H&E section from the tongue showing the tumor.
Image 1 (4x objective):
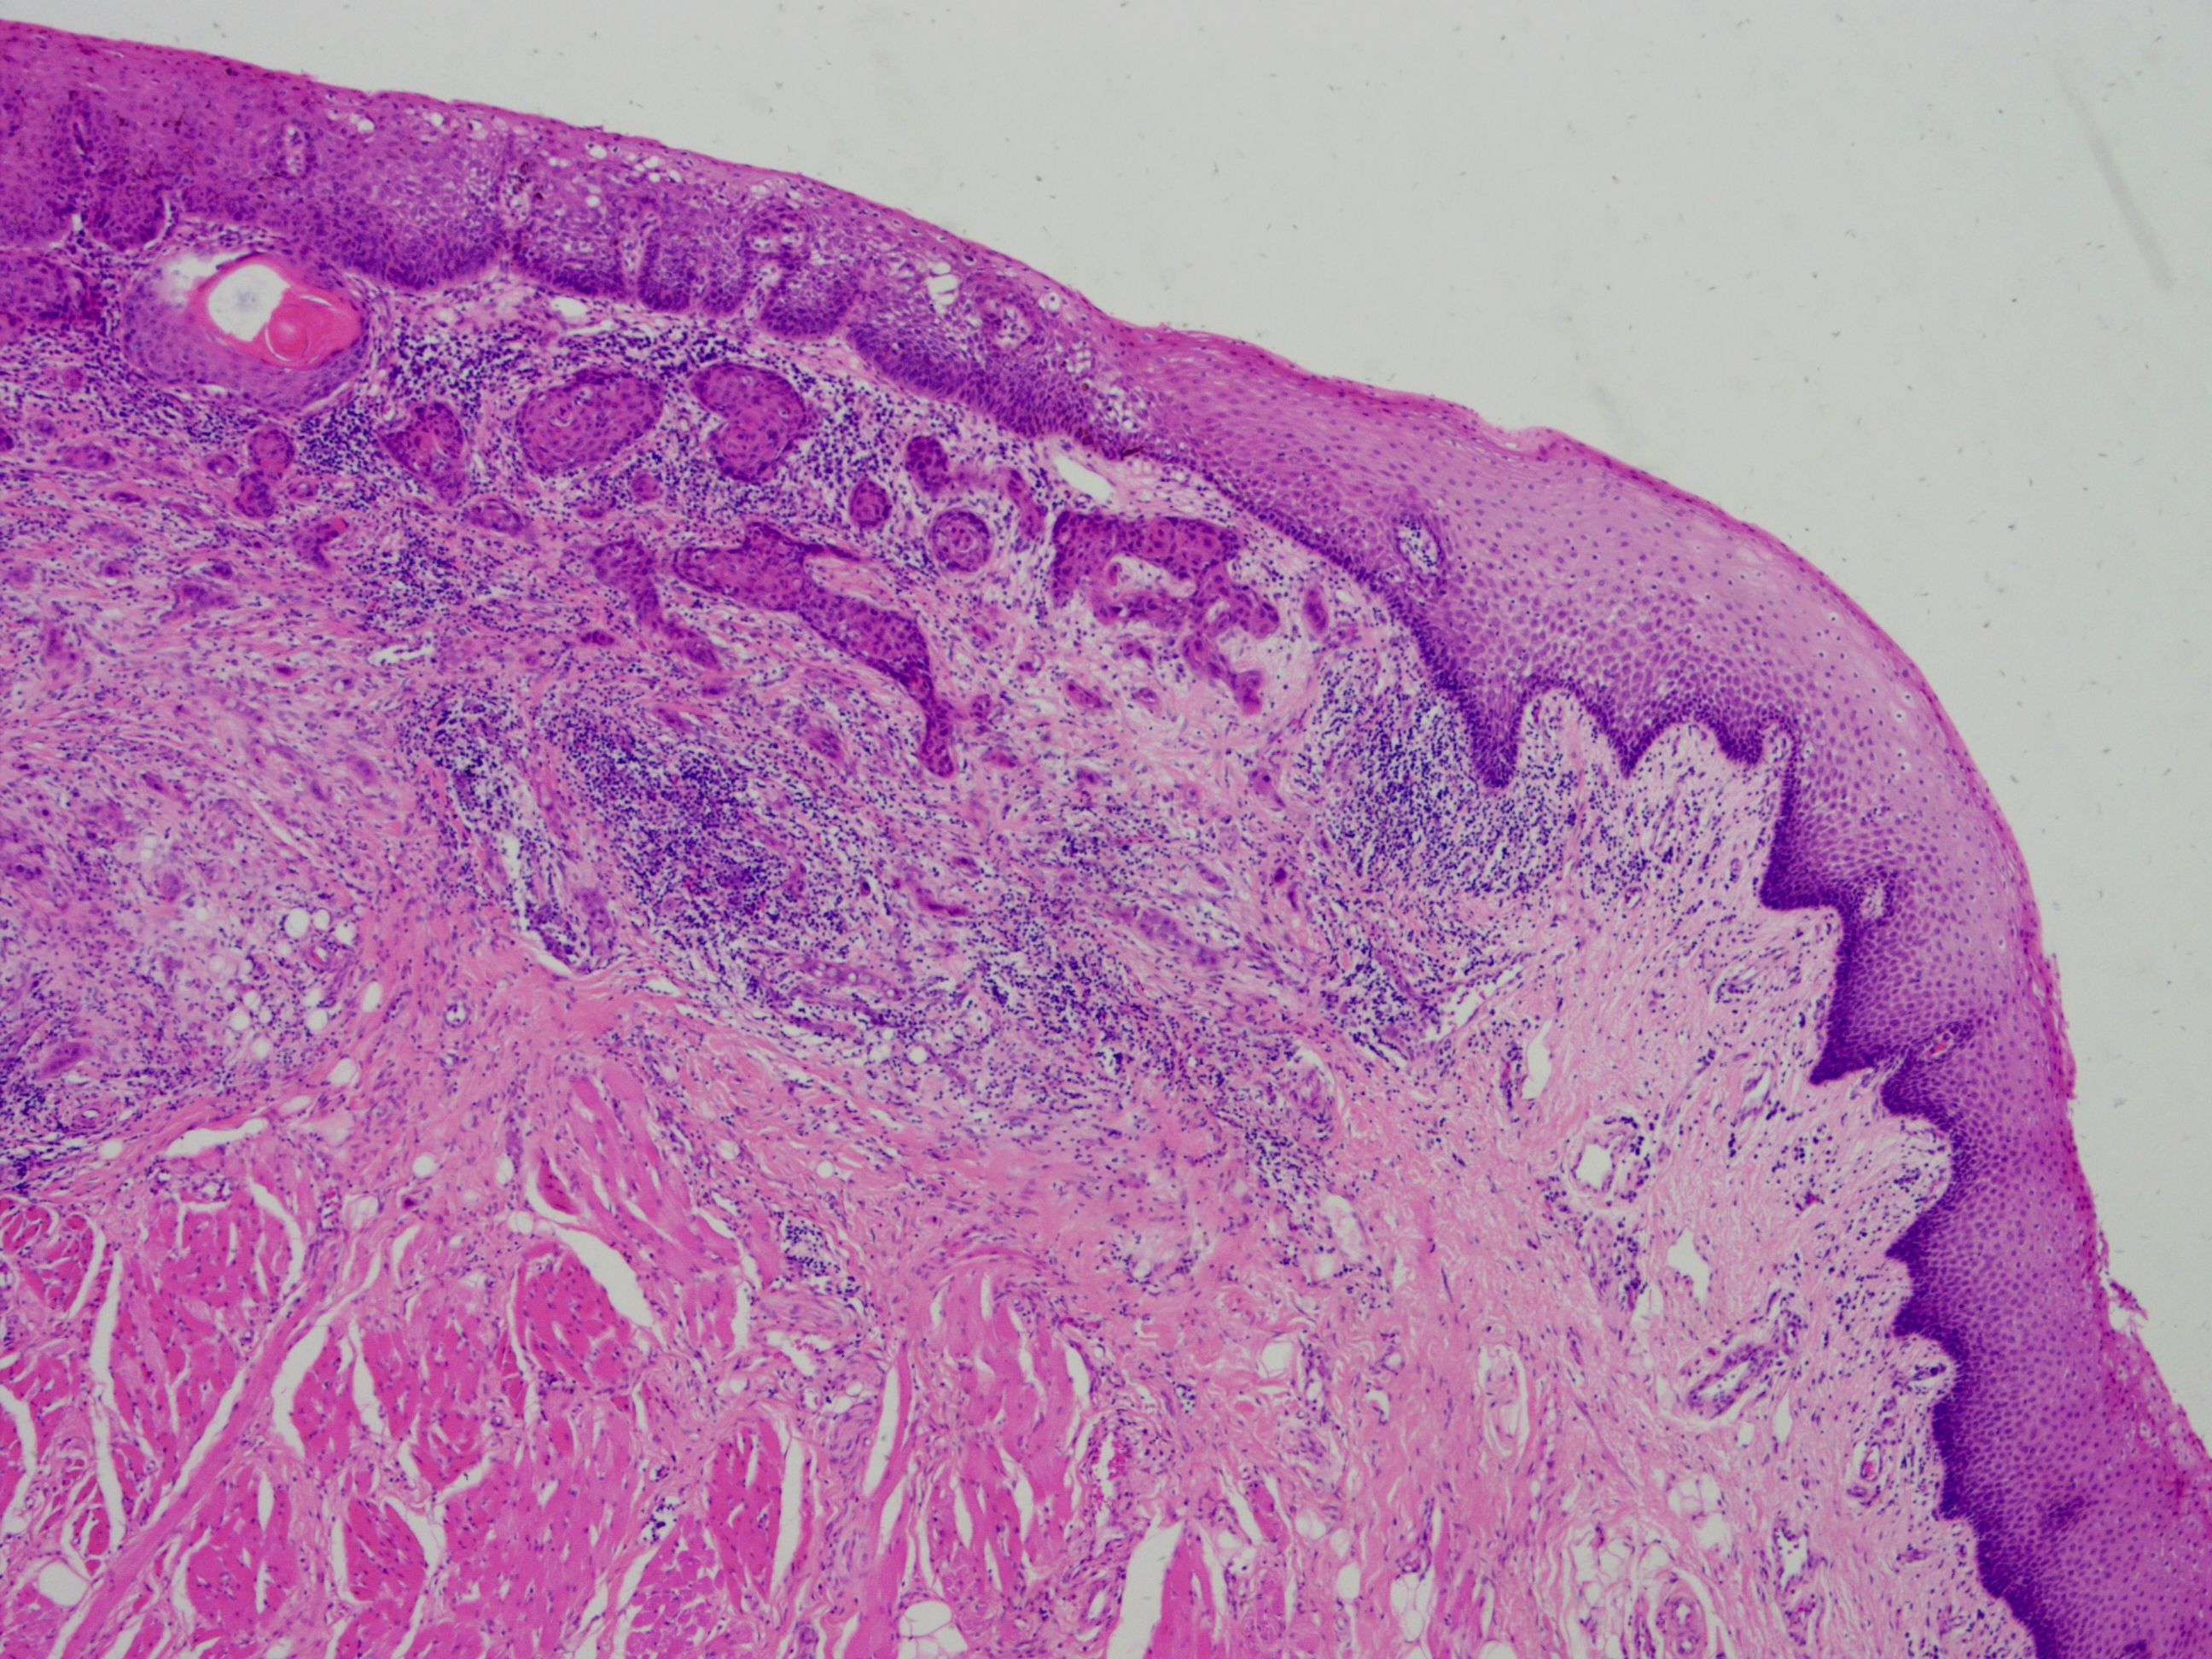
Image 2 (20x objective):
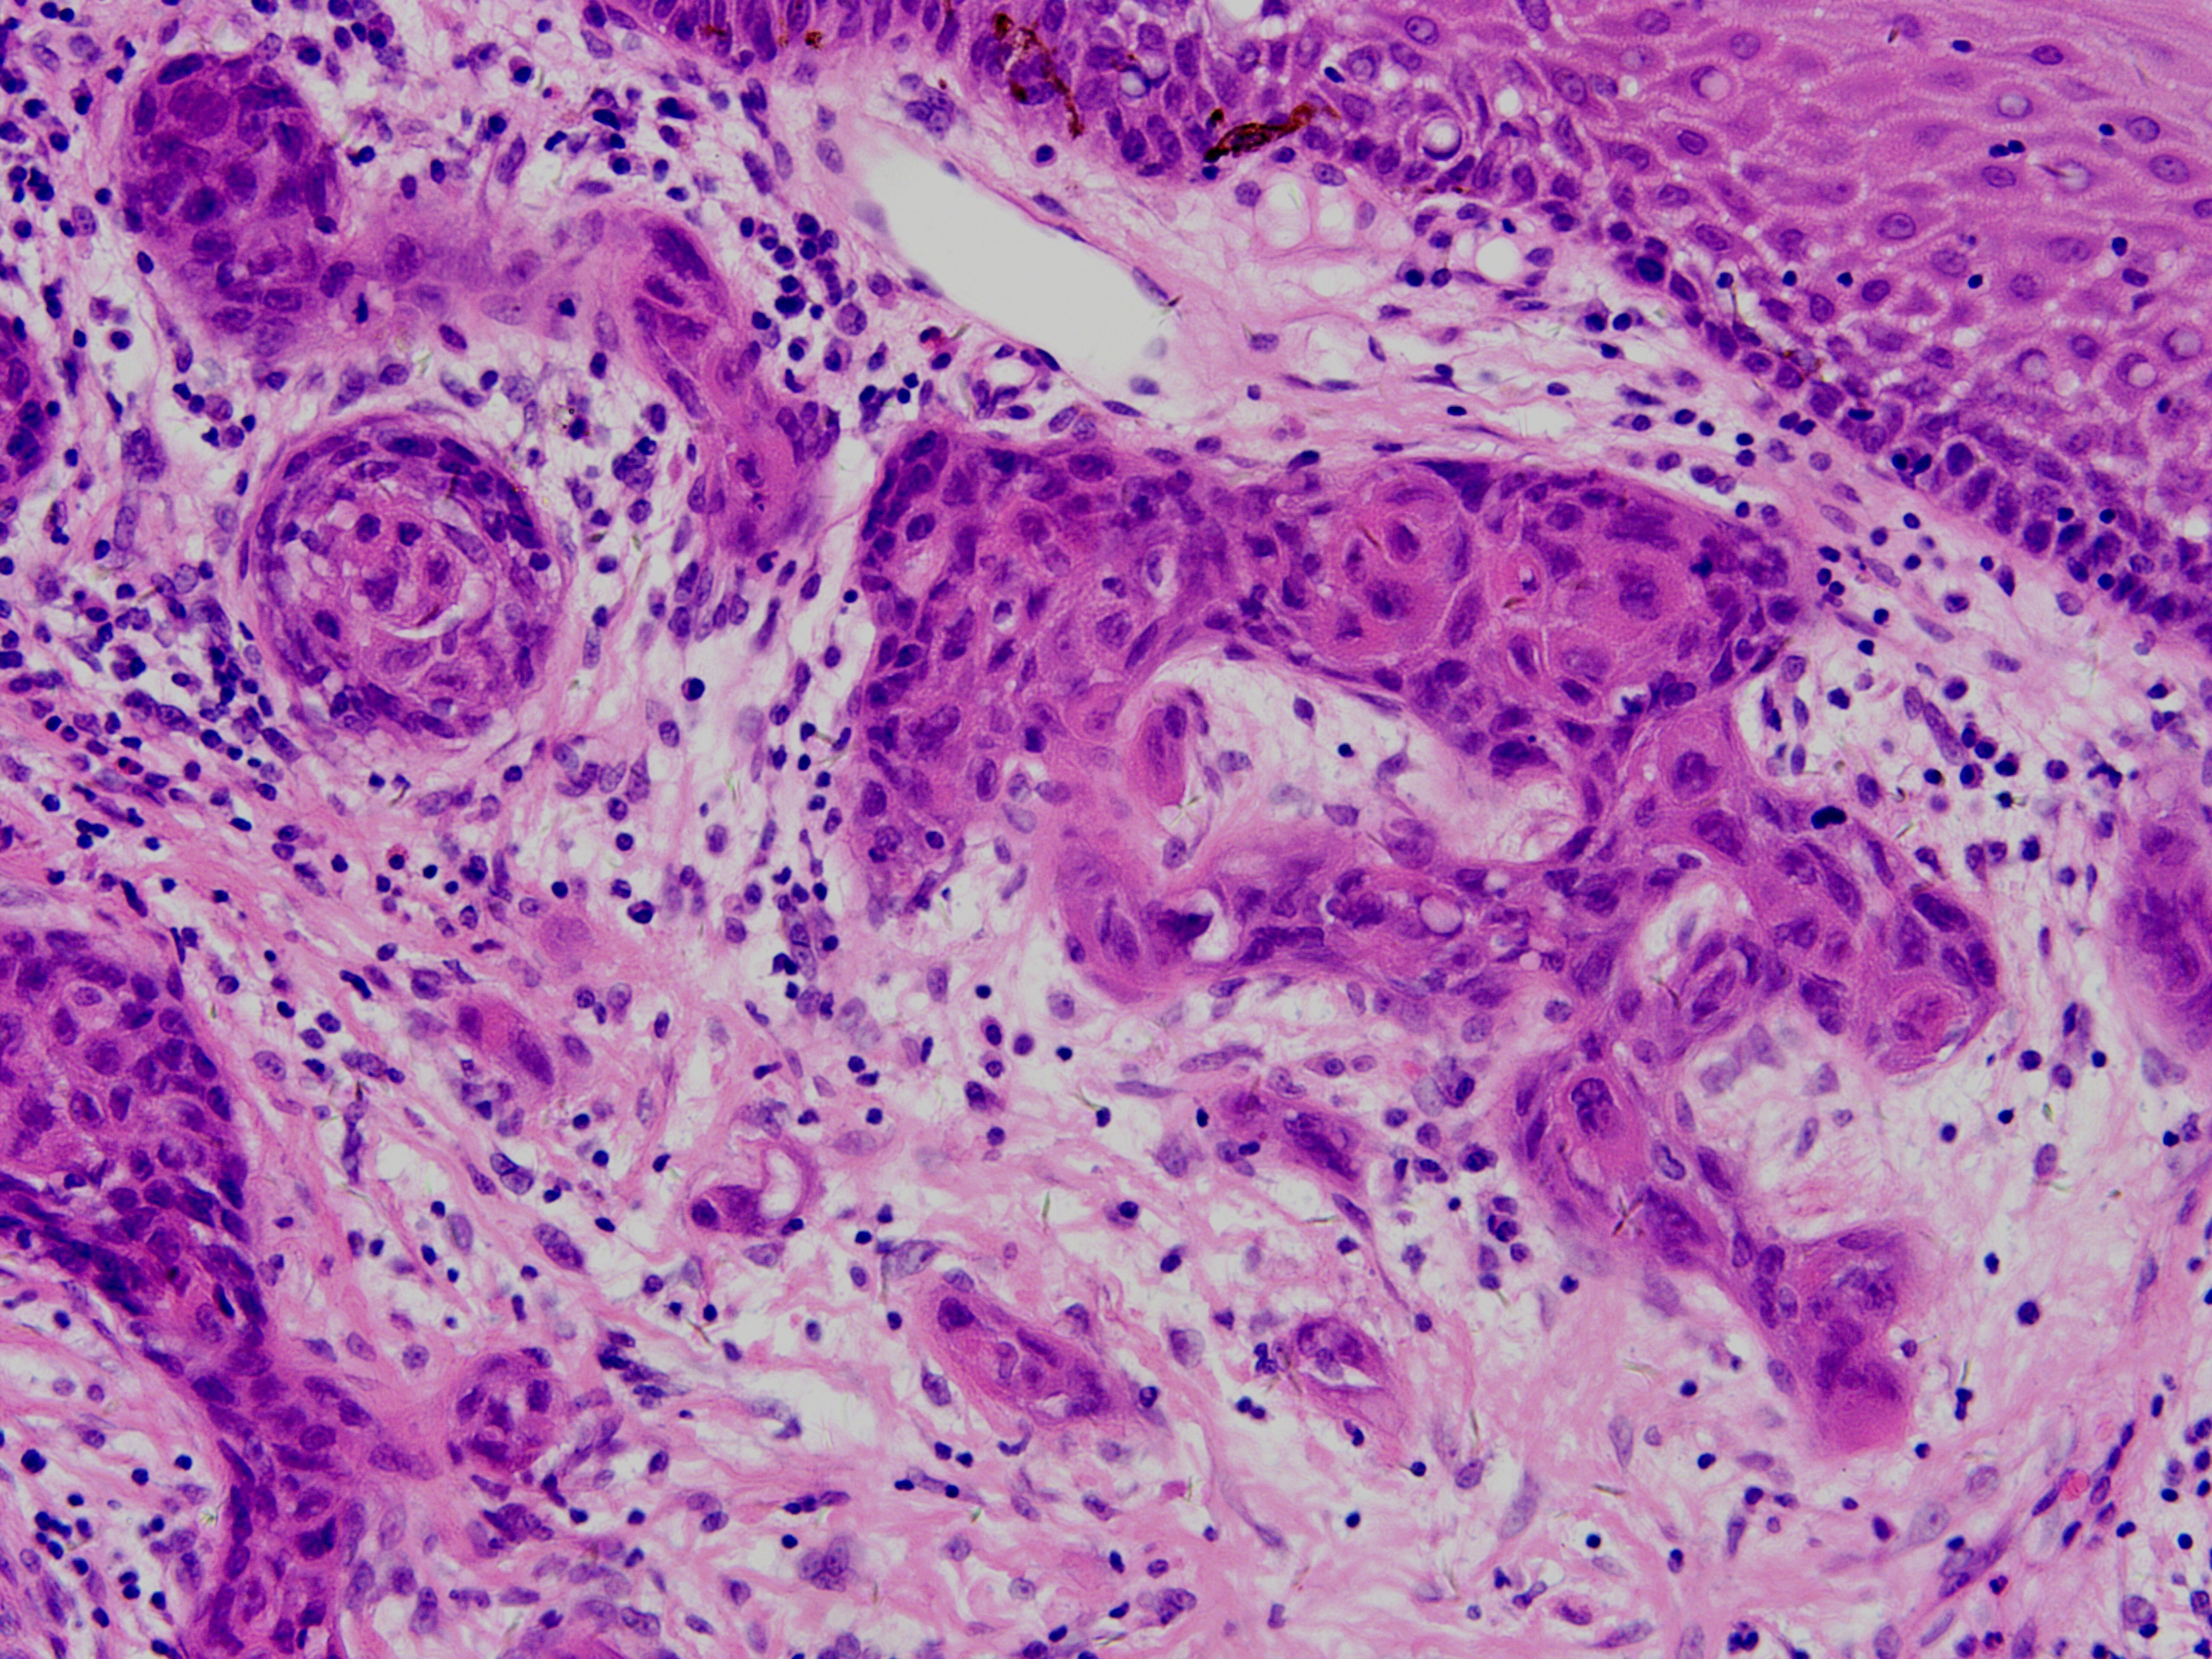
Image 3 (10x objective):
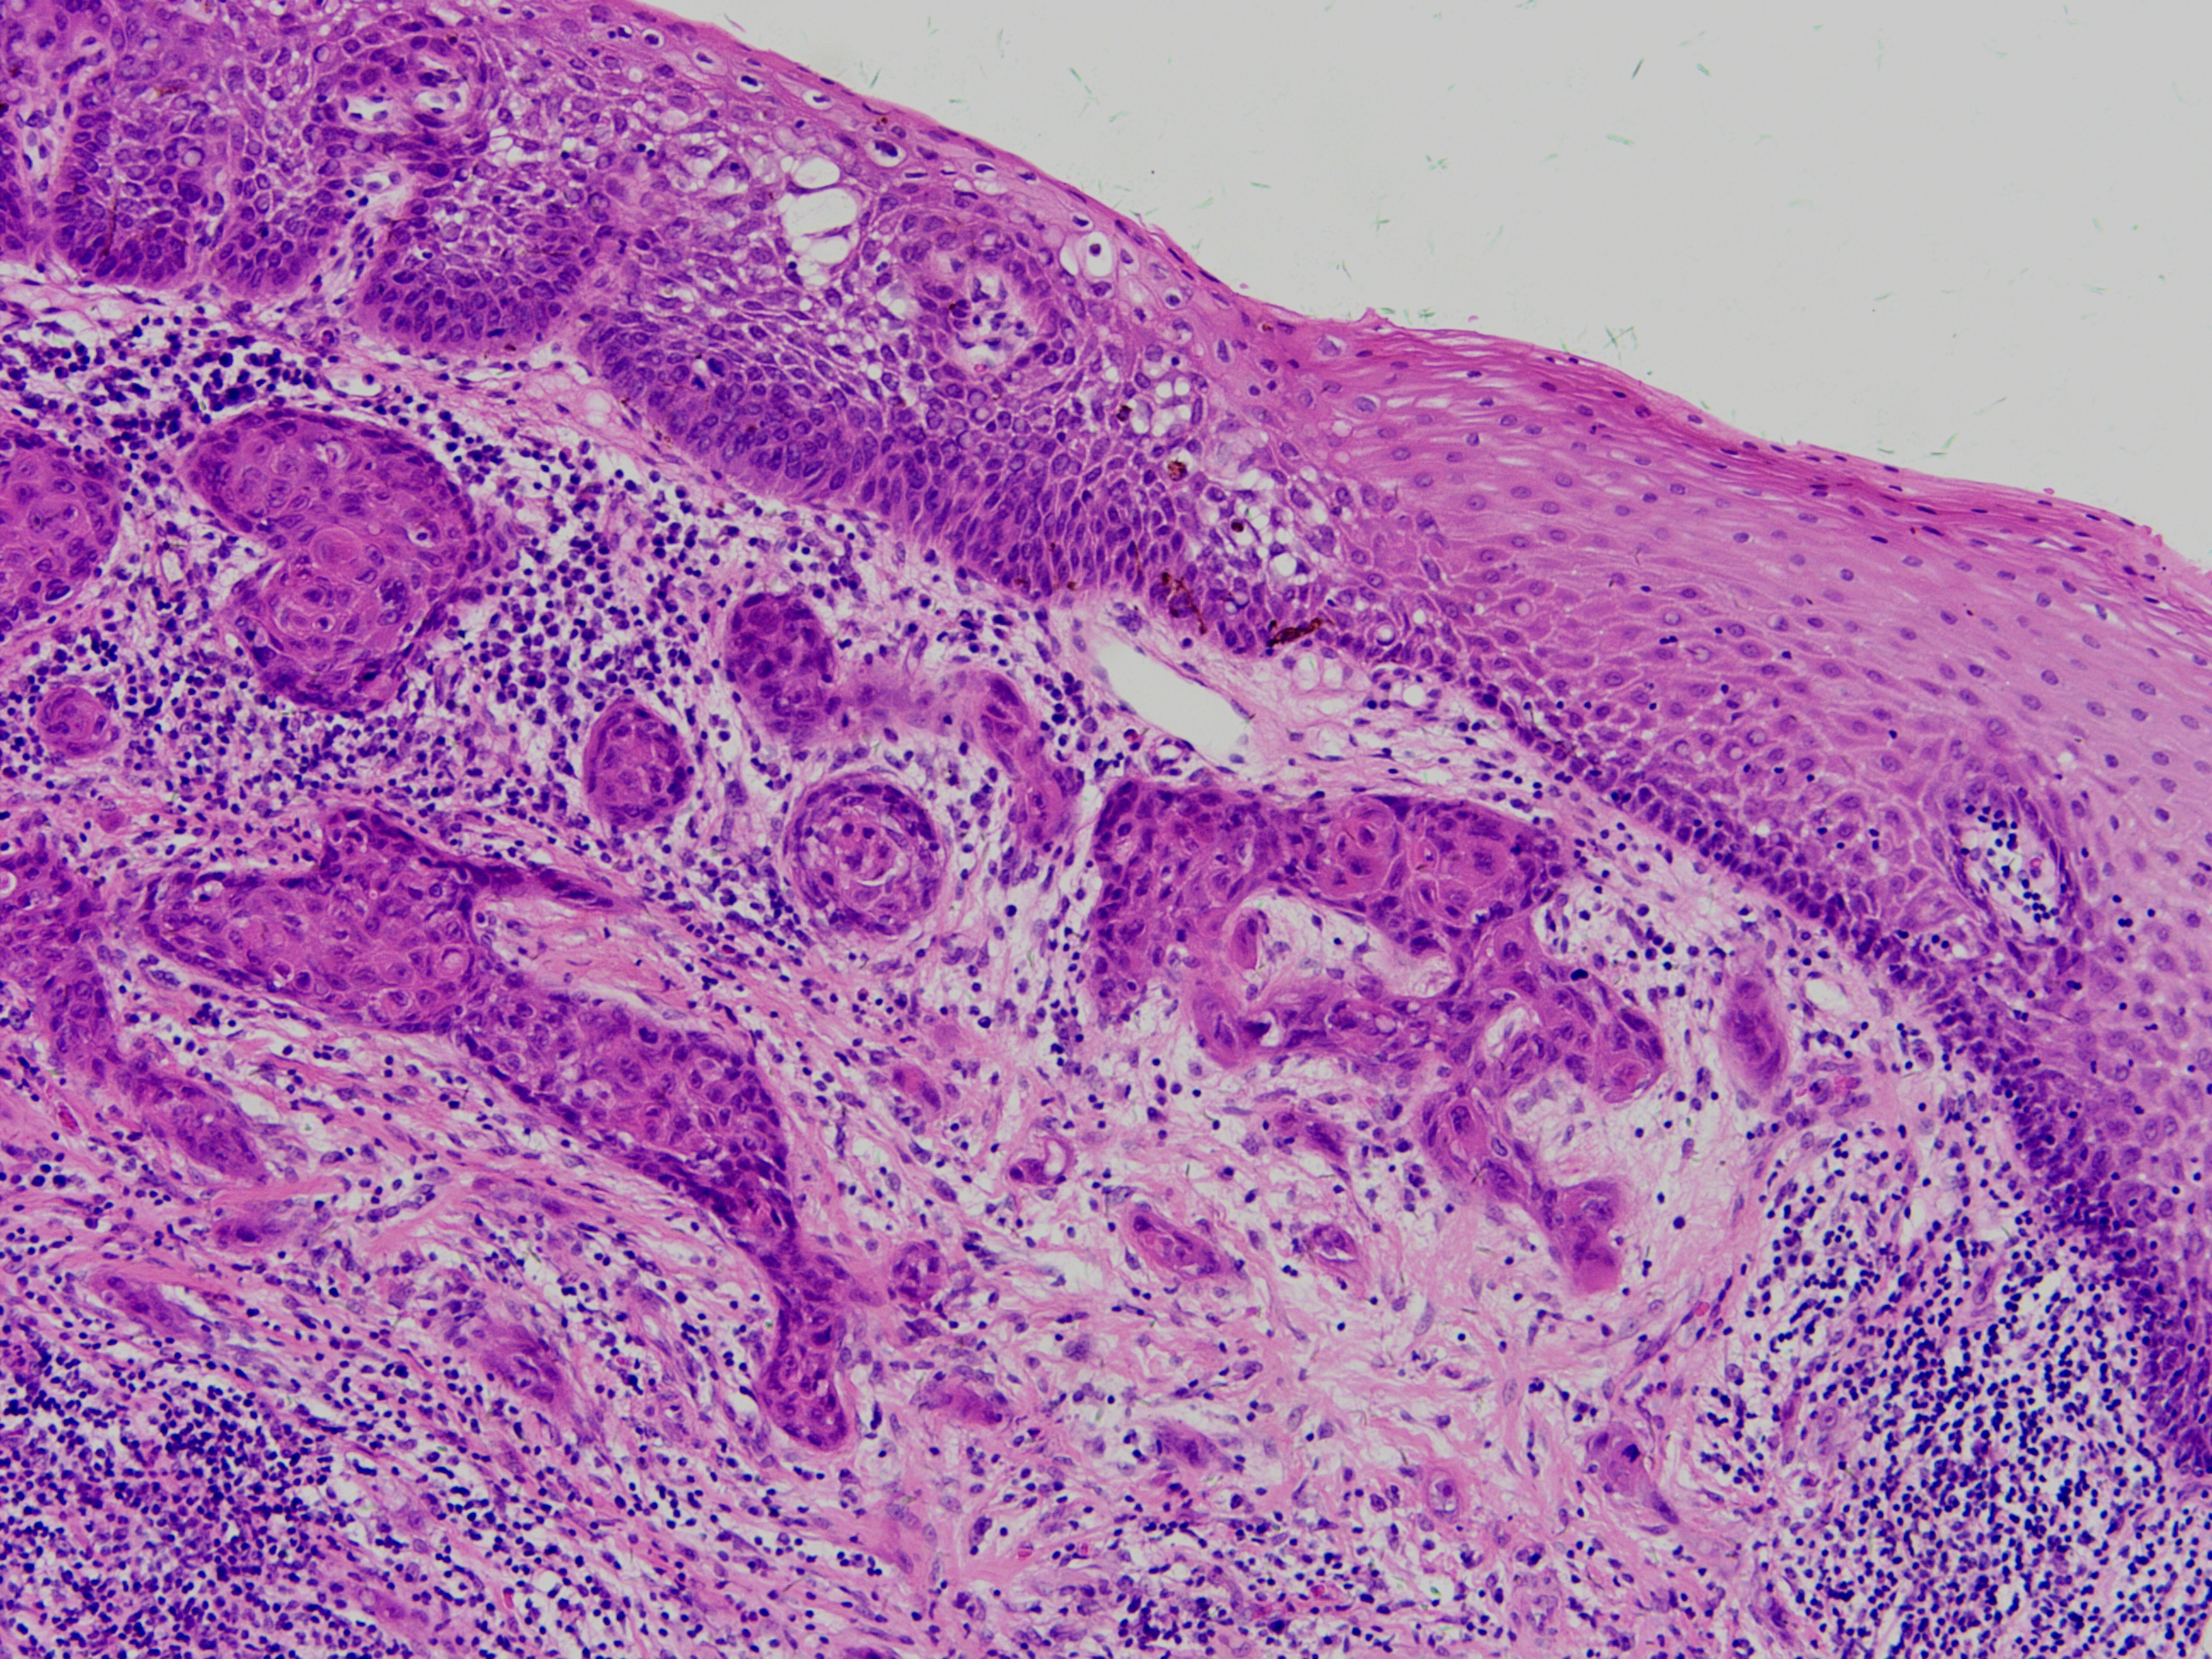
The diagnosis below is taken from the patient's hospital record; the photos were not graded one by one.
{
  "diagnosis": "oral squamous cell carcinoma",
  "differentiation": "moderately differentiated"
}